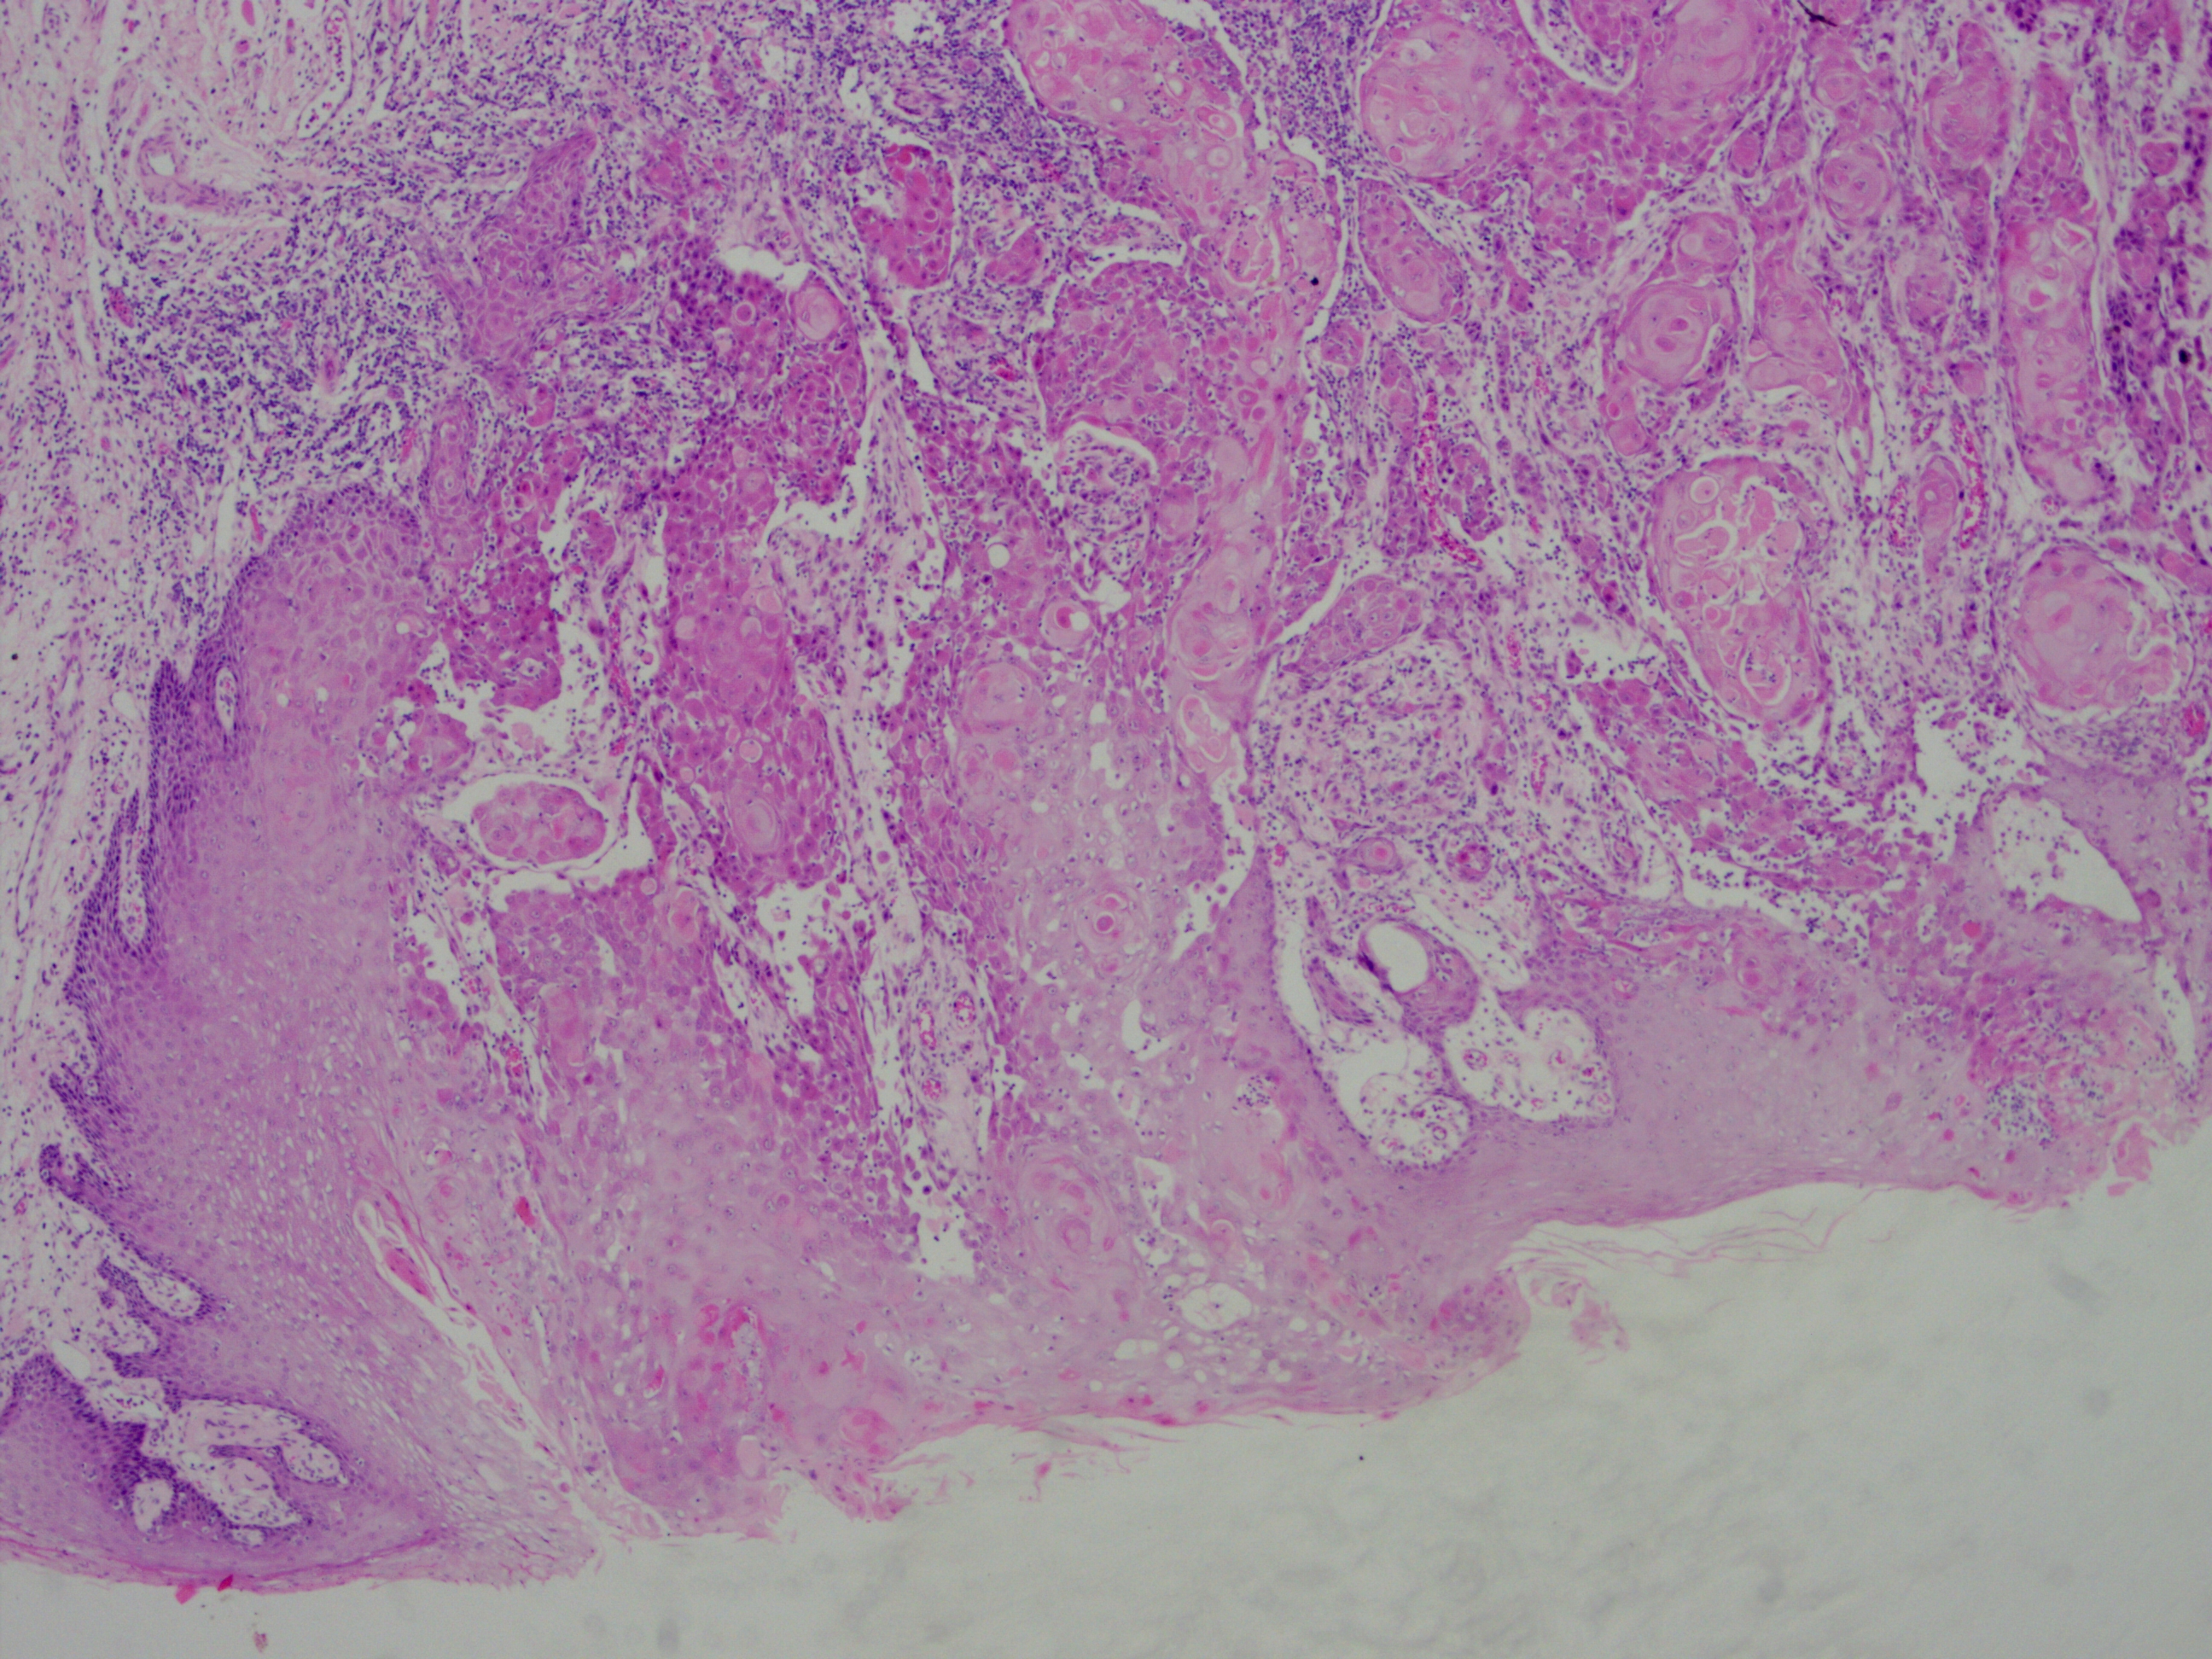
Above: original magnification x40.
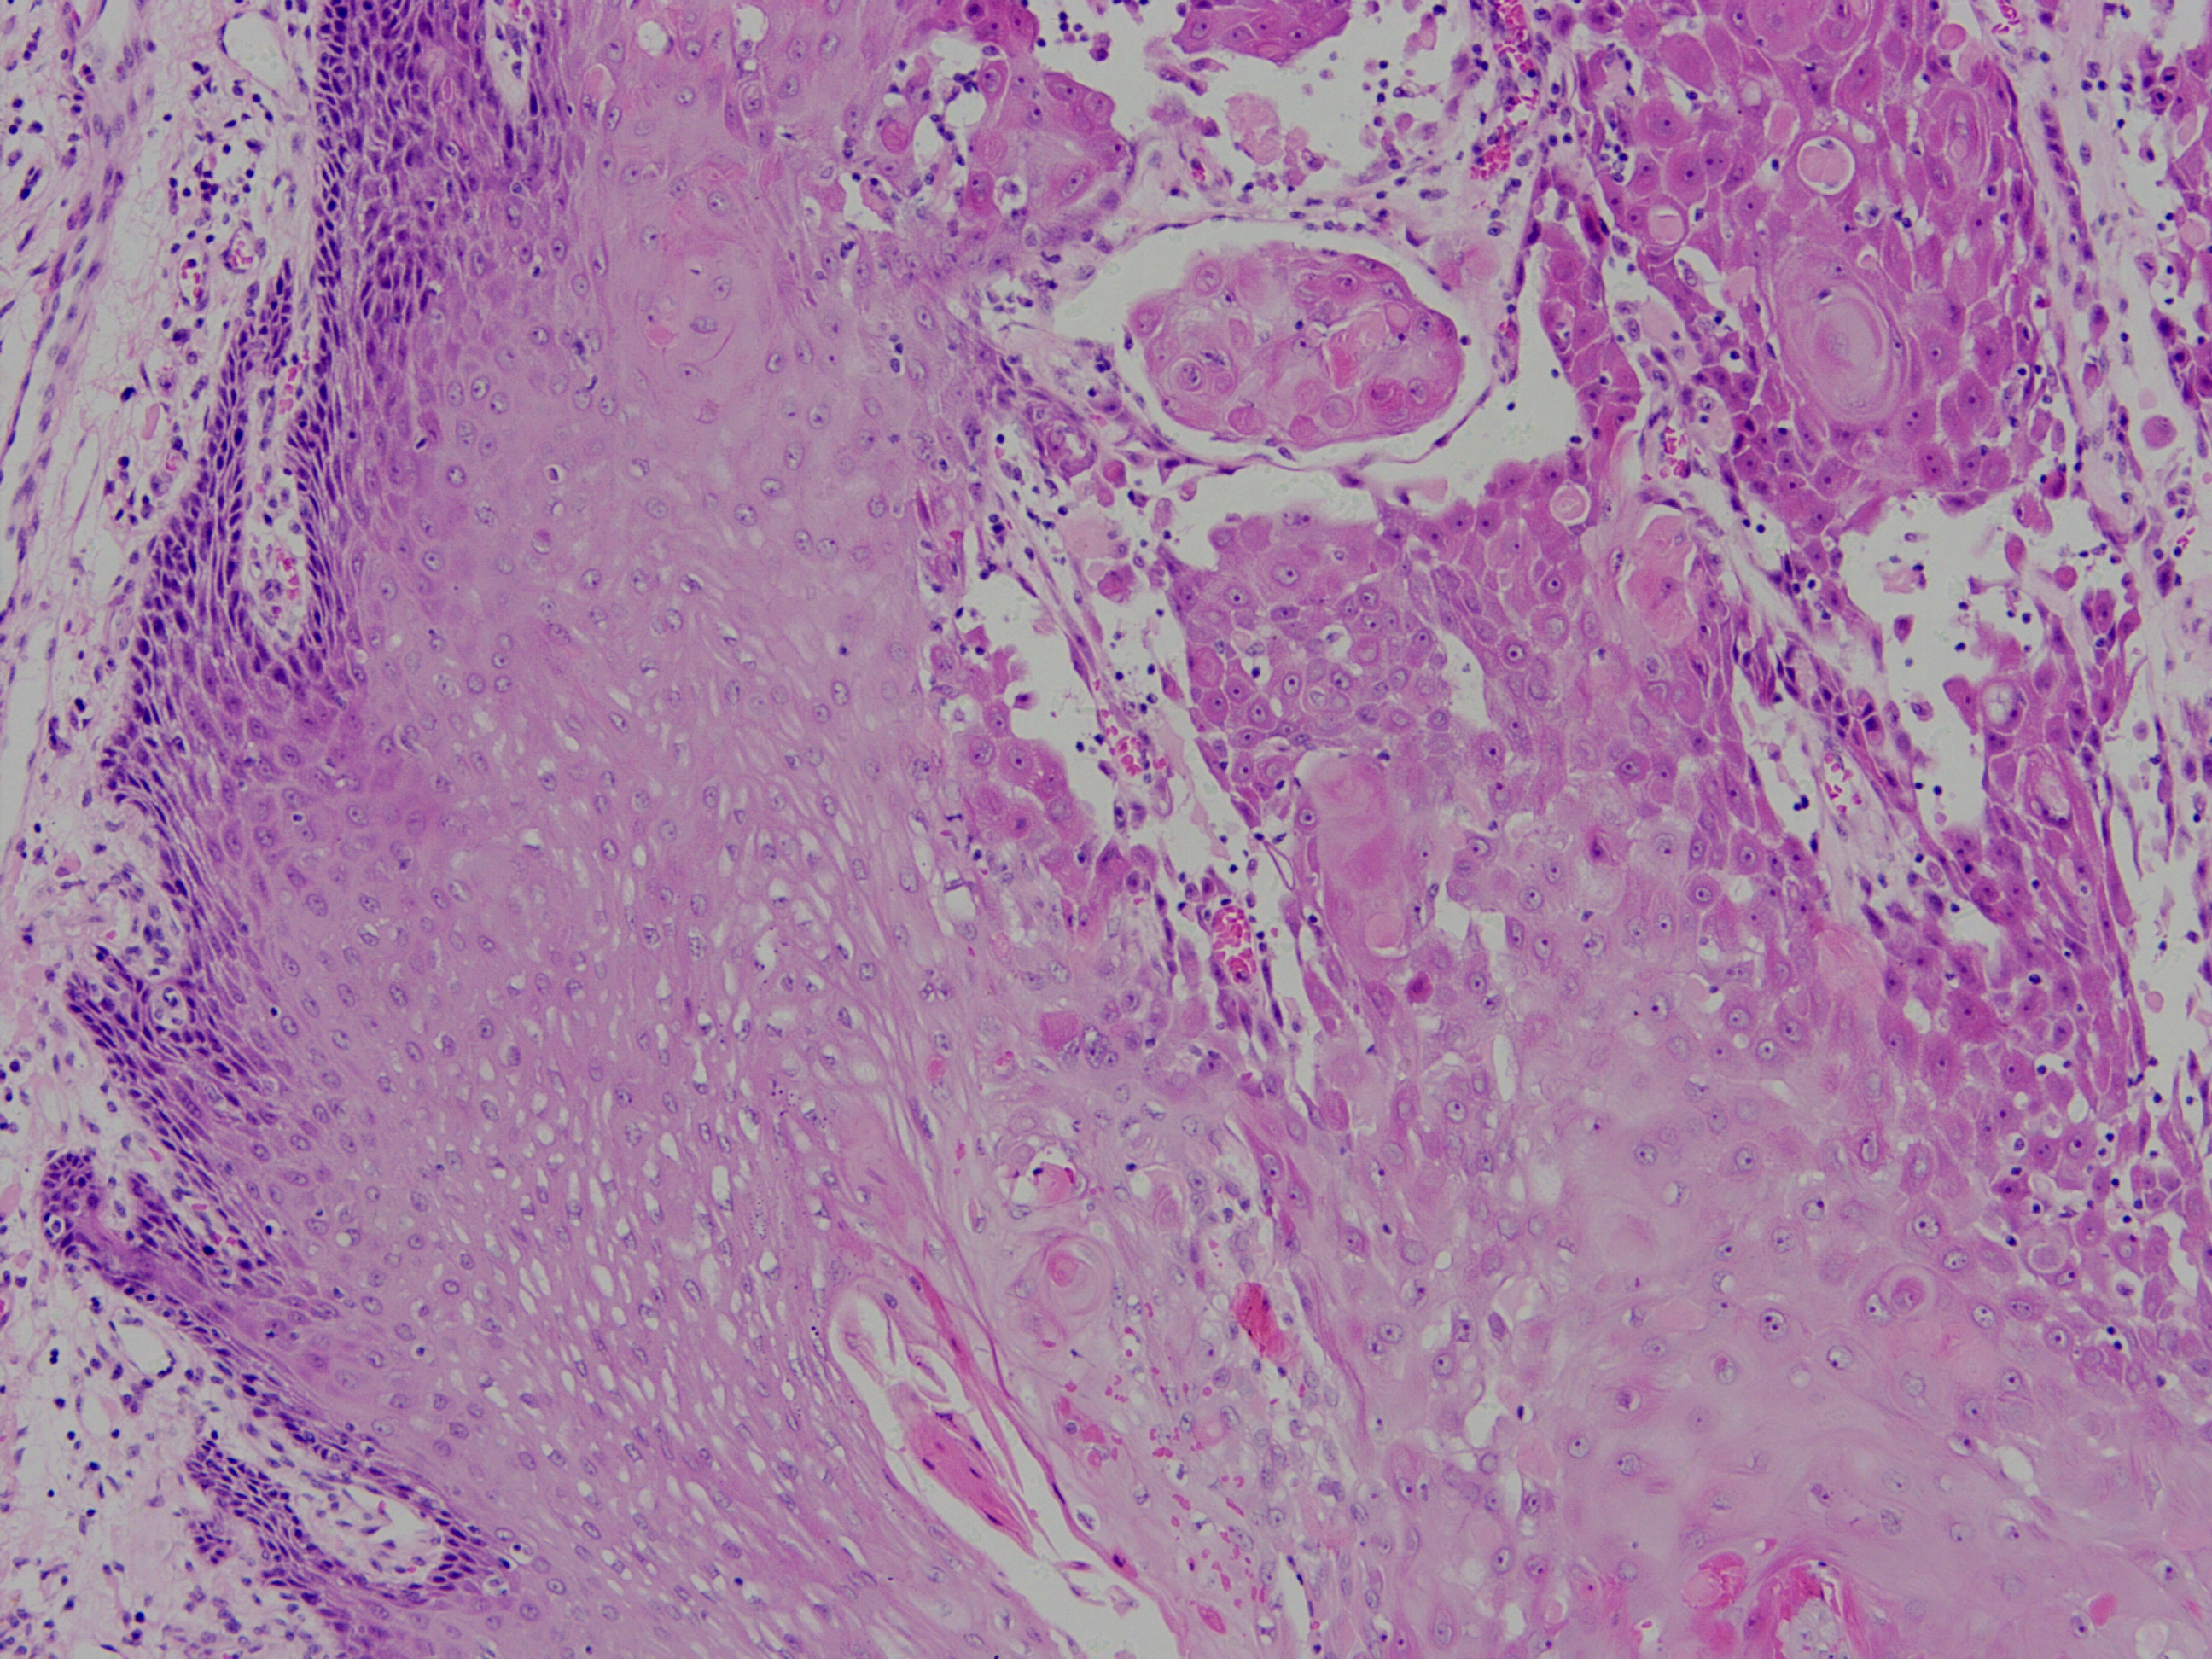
Above: original magnification x100.
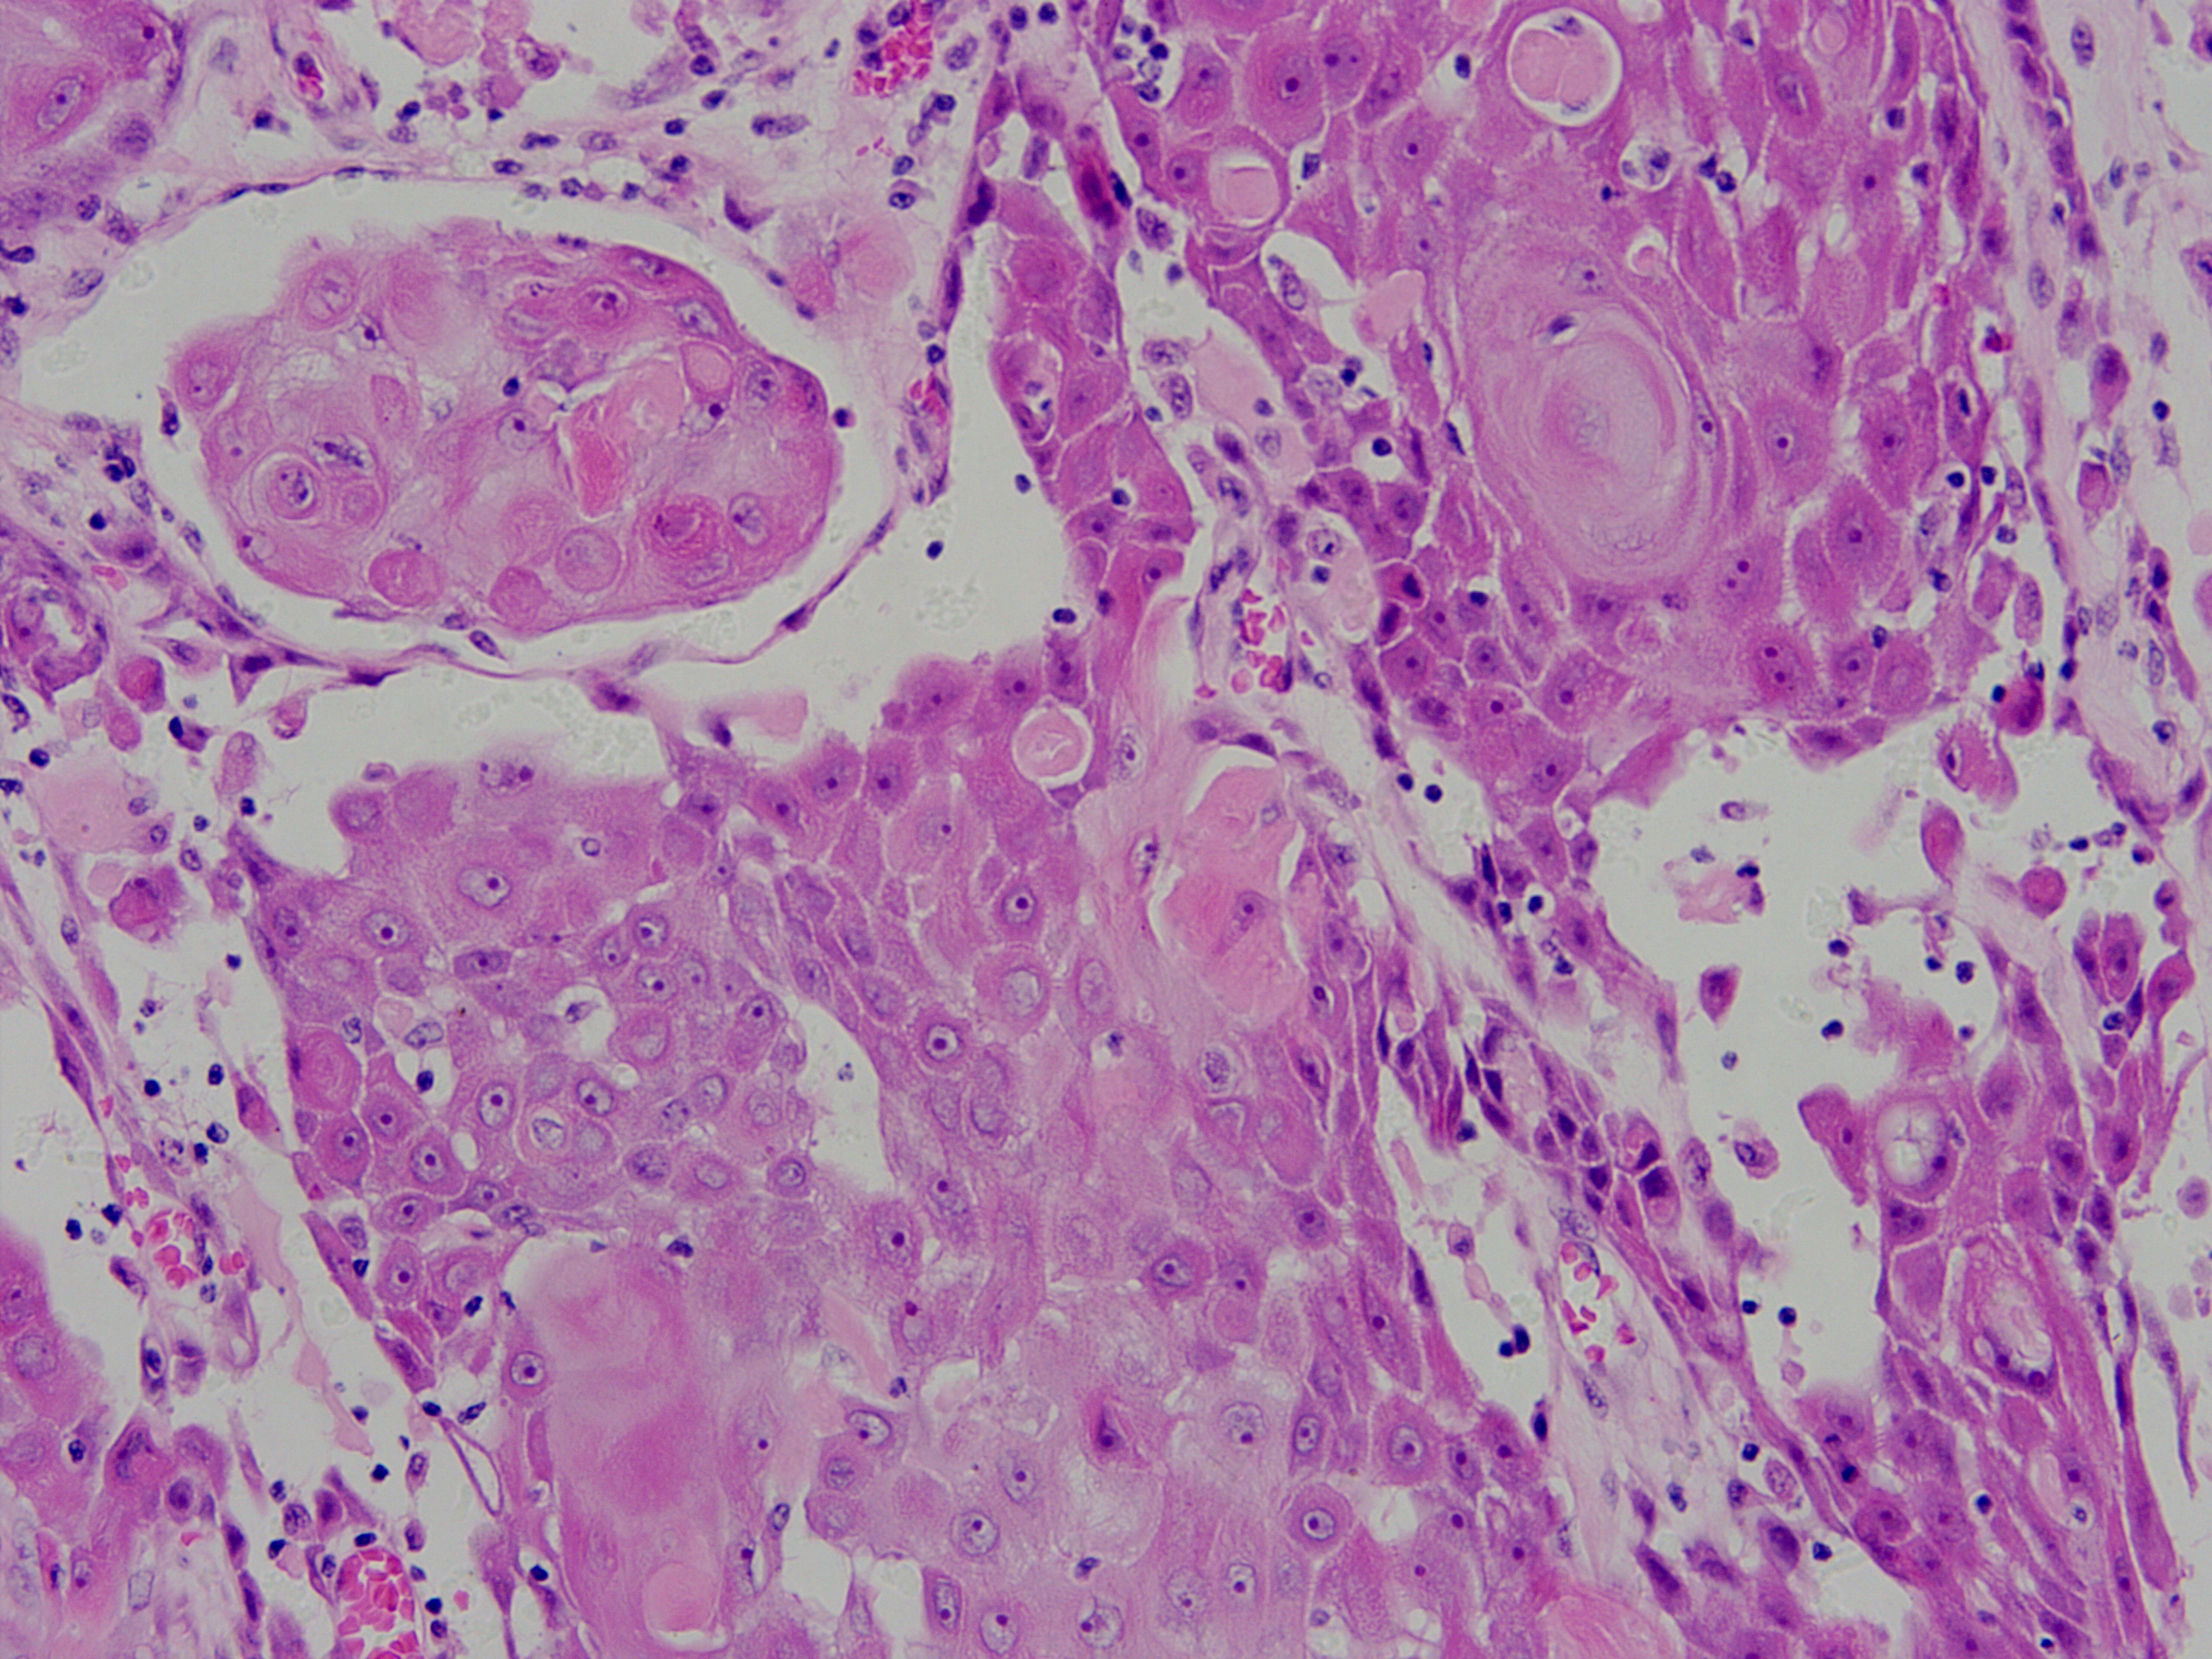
Above: original magnification x200.
Histology of a lesion of the tongue (H&E). The pathologist photographed the tumor.
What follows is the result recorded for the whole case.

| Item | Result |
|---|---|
| Diagnosis | oral squamous cell carcinoma |
| Histologic grade | well differentiated |